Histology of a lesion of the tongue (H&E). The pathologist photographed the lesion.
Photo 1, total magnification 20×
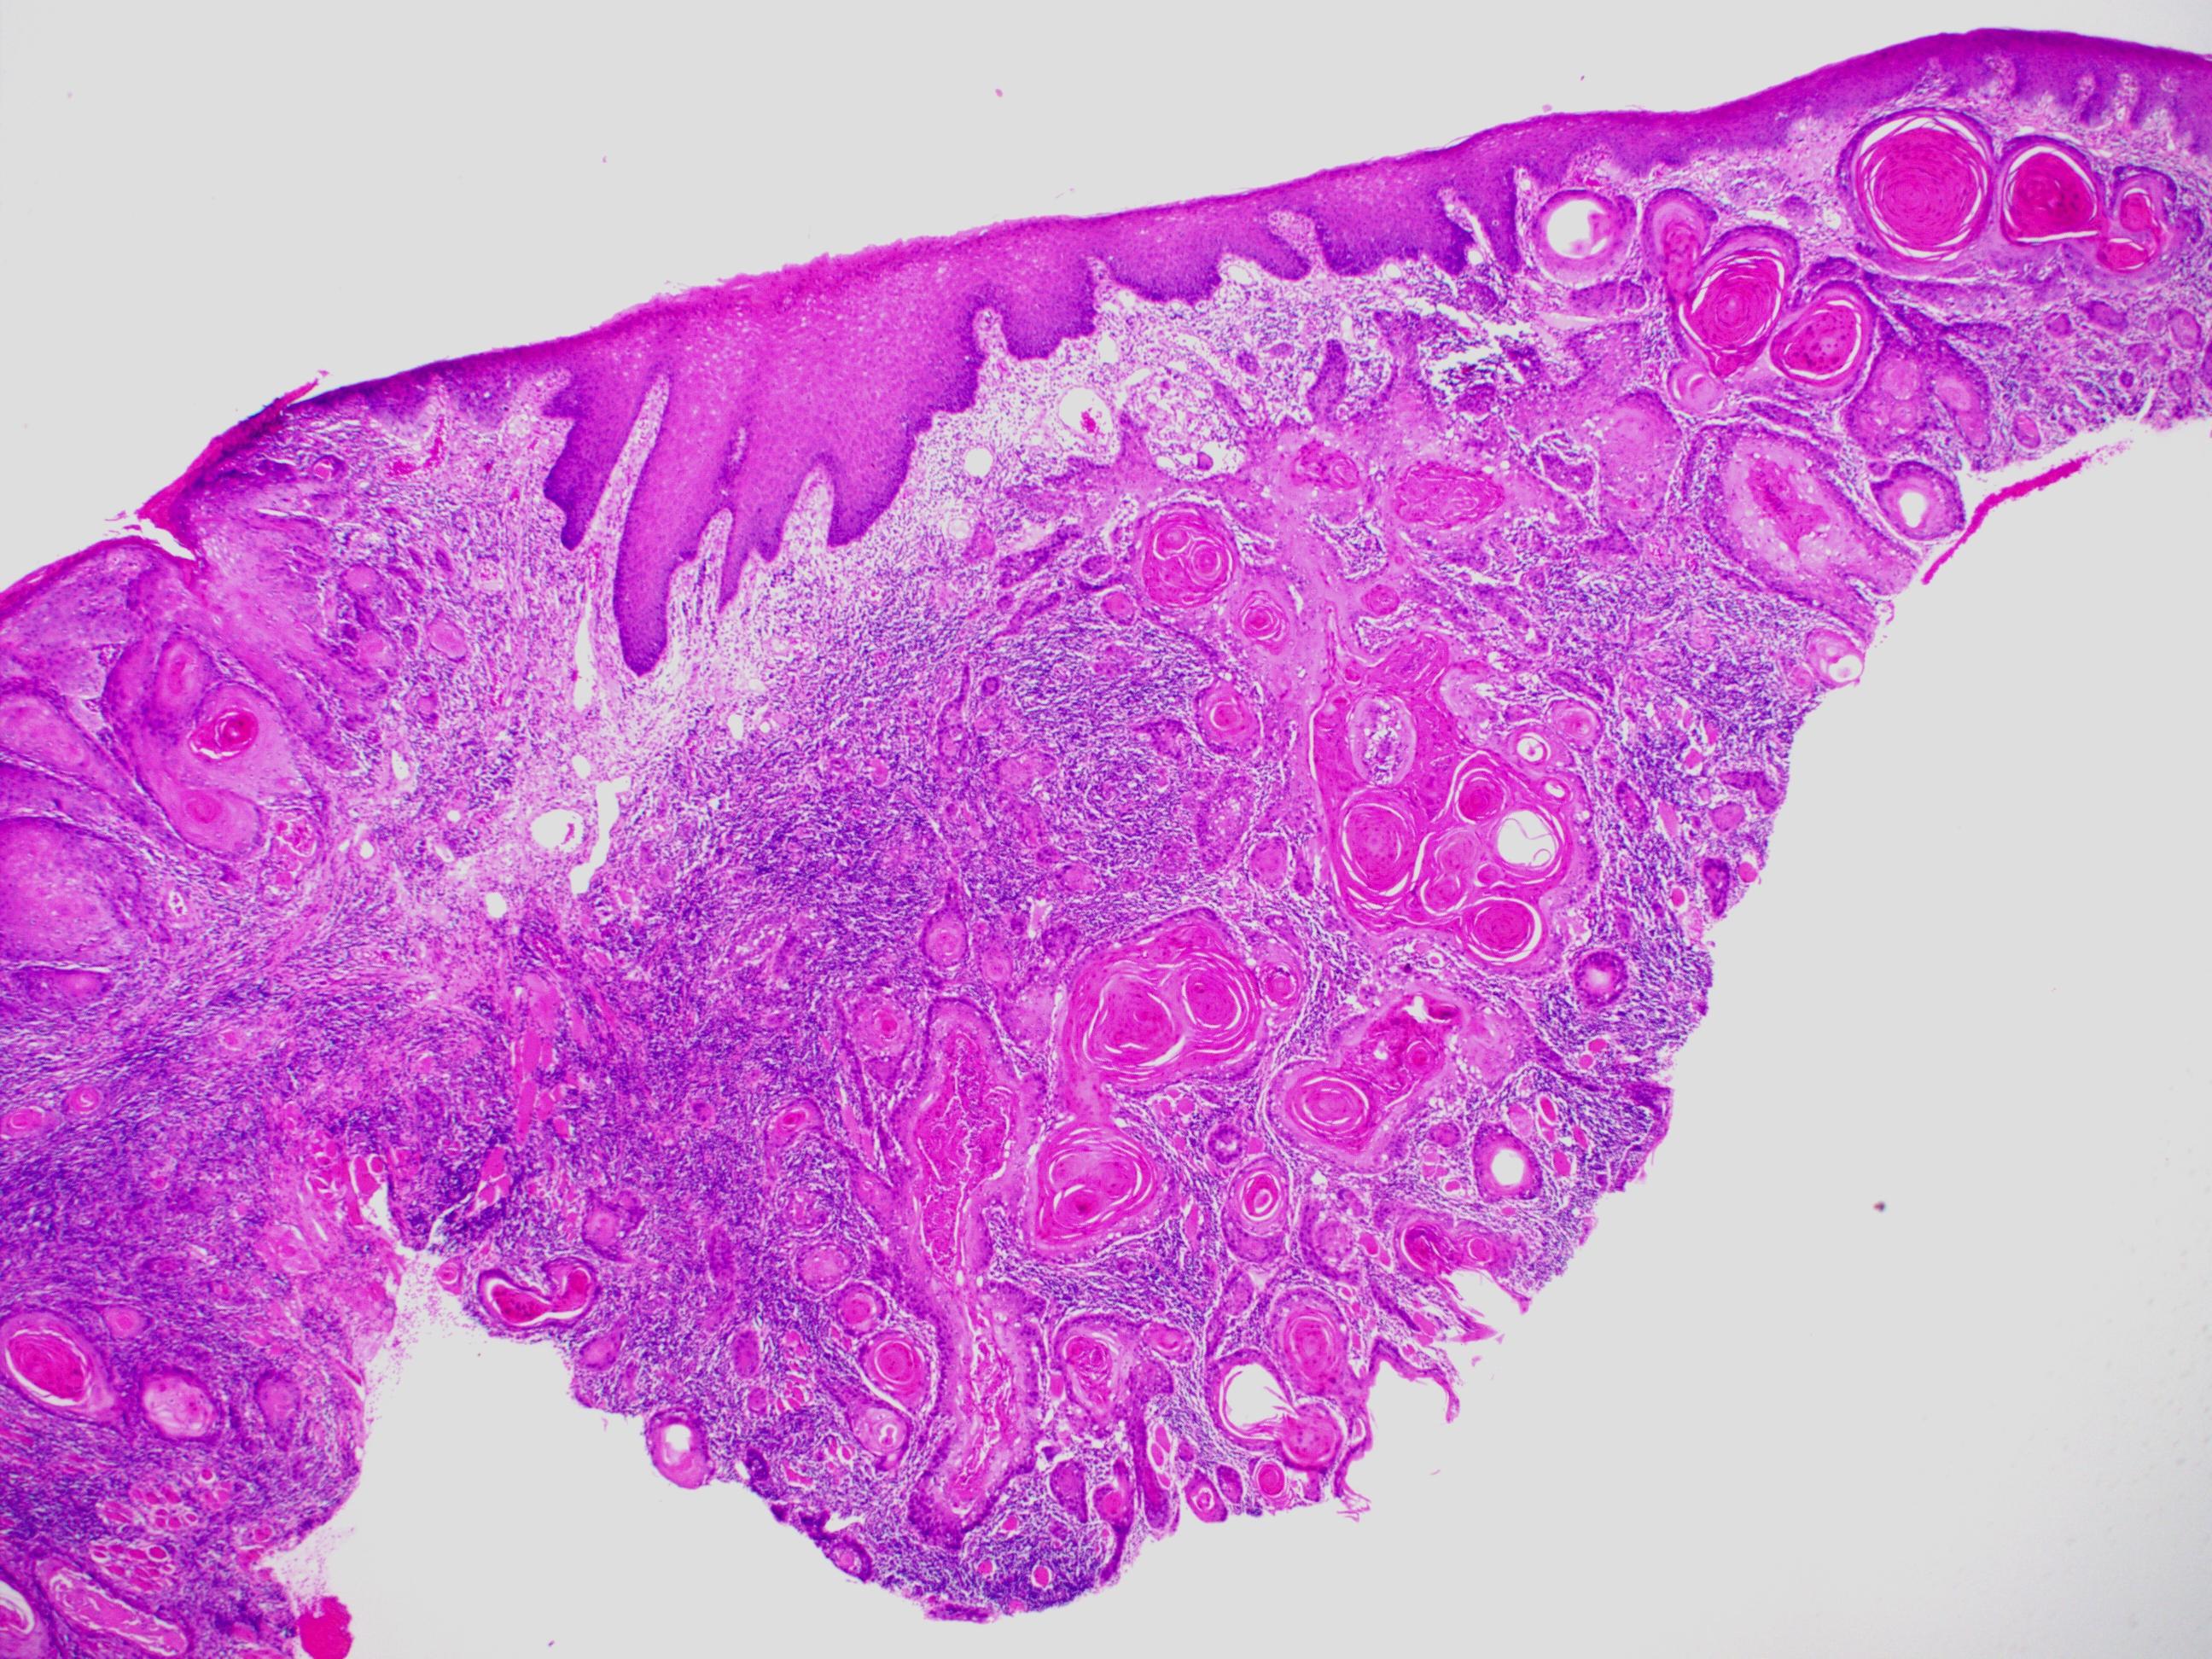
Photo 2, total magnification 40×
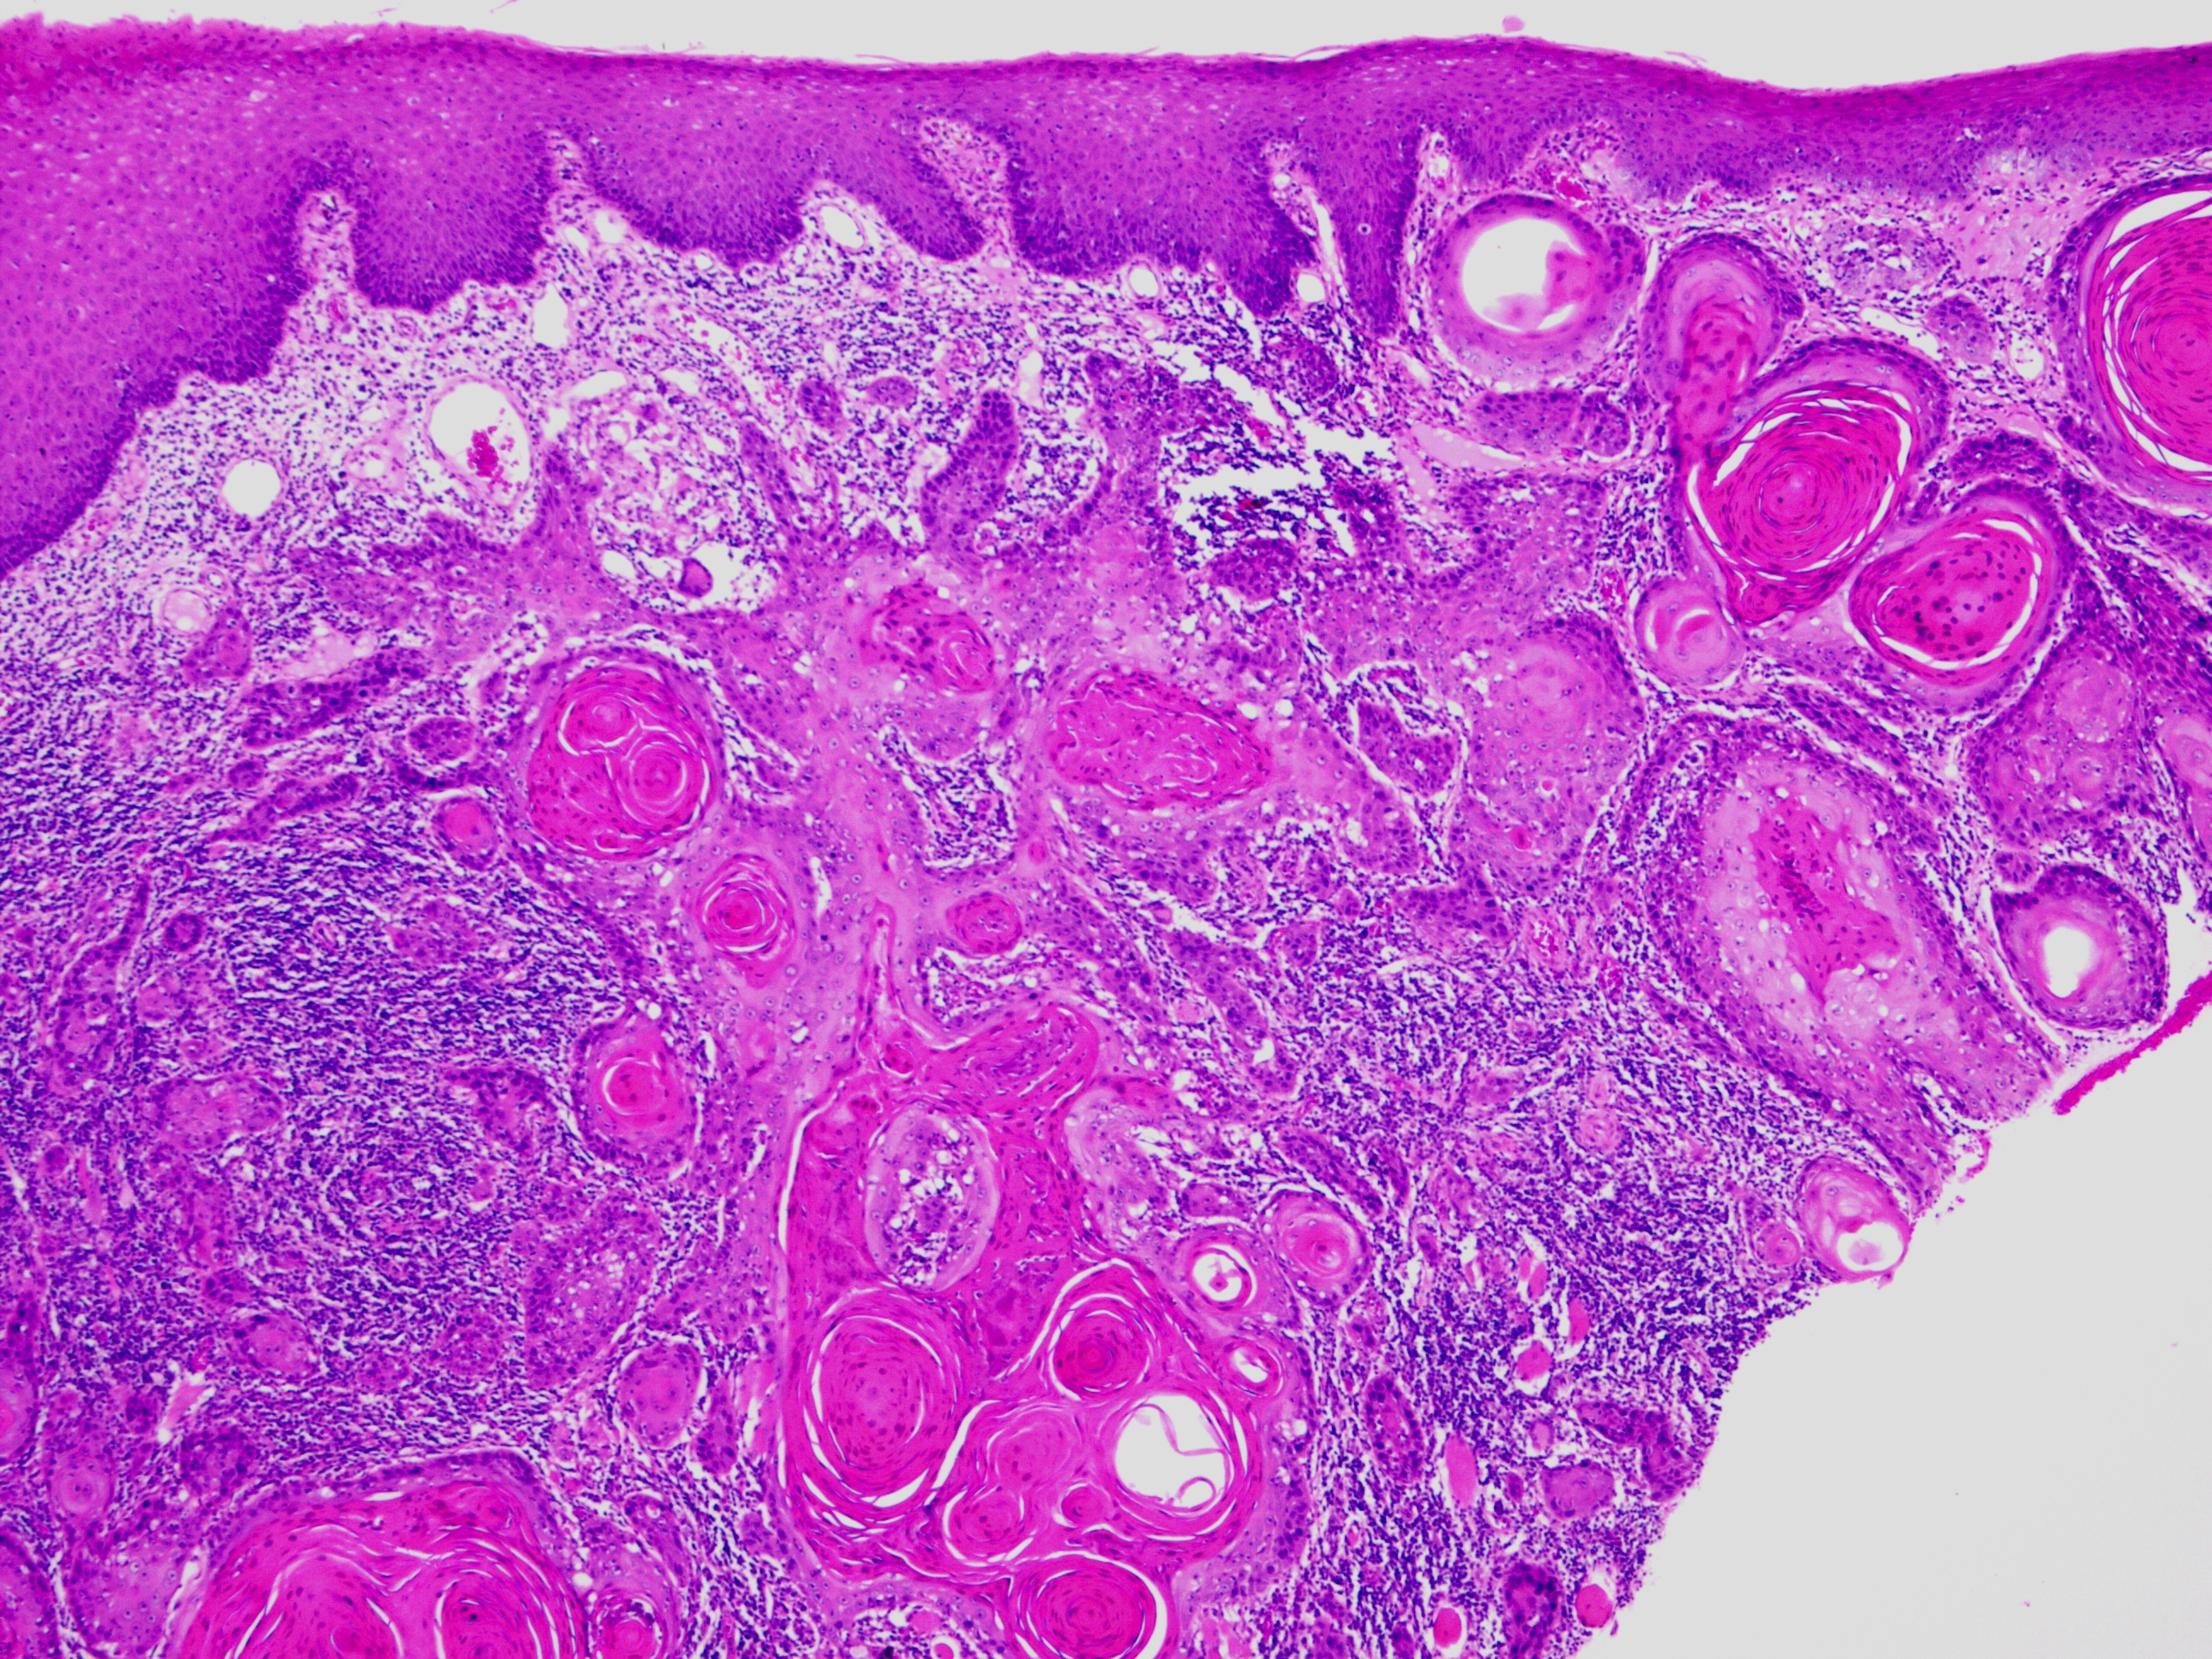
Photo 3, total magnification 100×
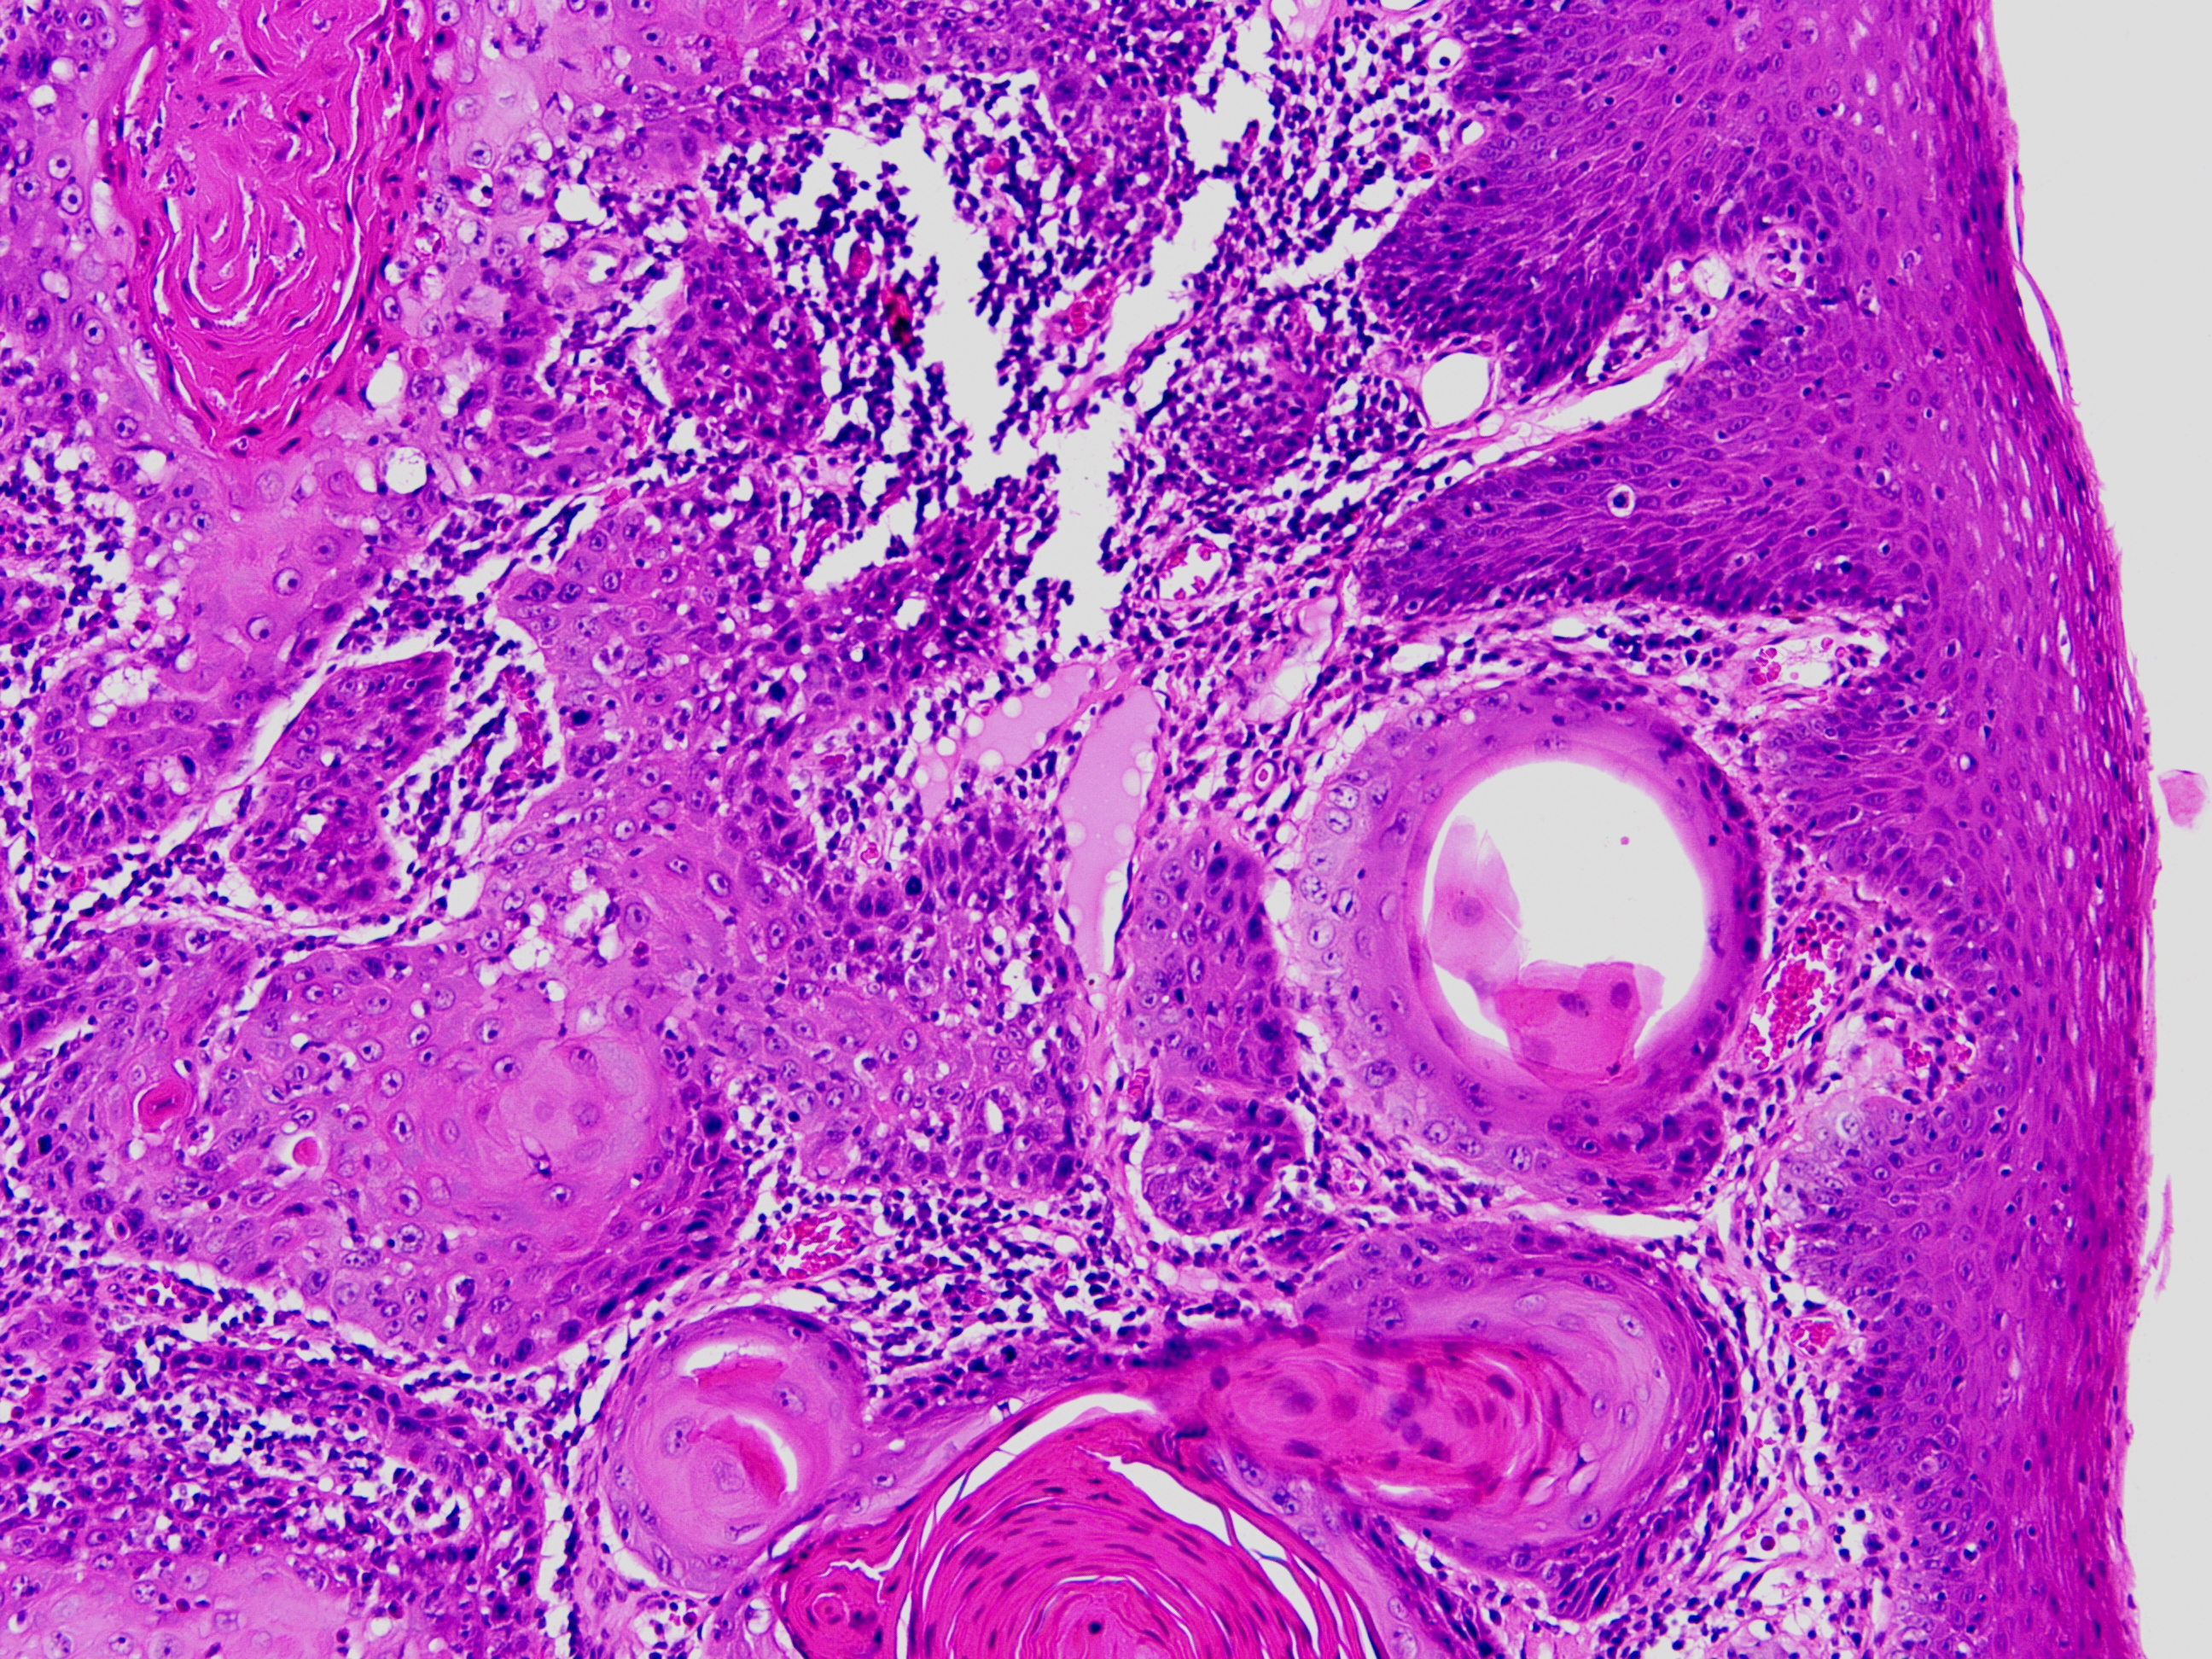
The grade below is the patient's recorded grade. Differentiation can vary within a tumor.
Diagnosis: squamous cell carcinoma
Tumor differentiation: moderately differentiated